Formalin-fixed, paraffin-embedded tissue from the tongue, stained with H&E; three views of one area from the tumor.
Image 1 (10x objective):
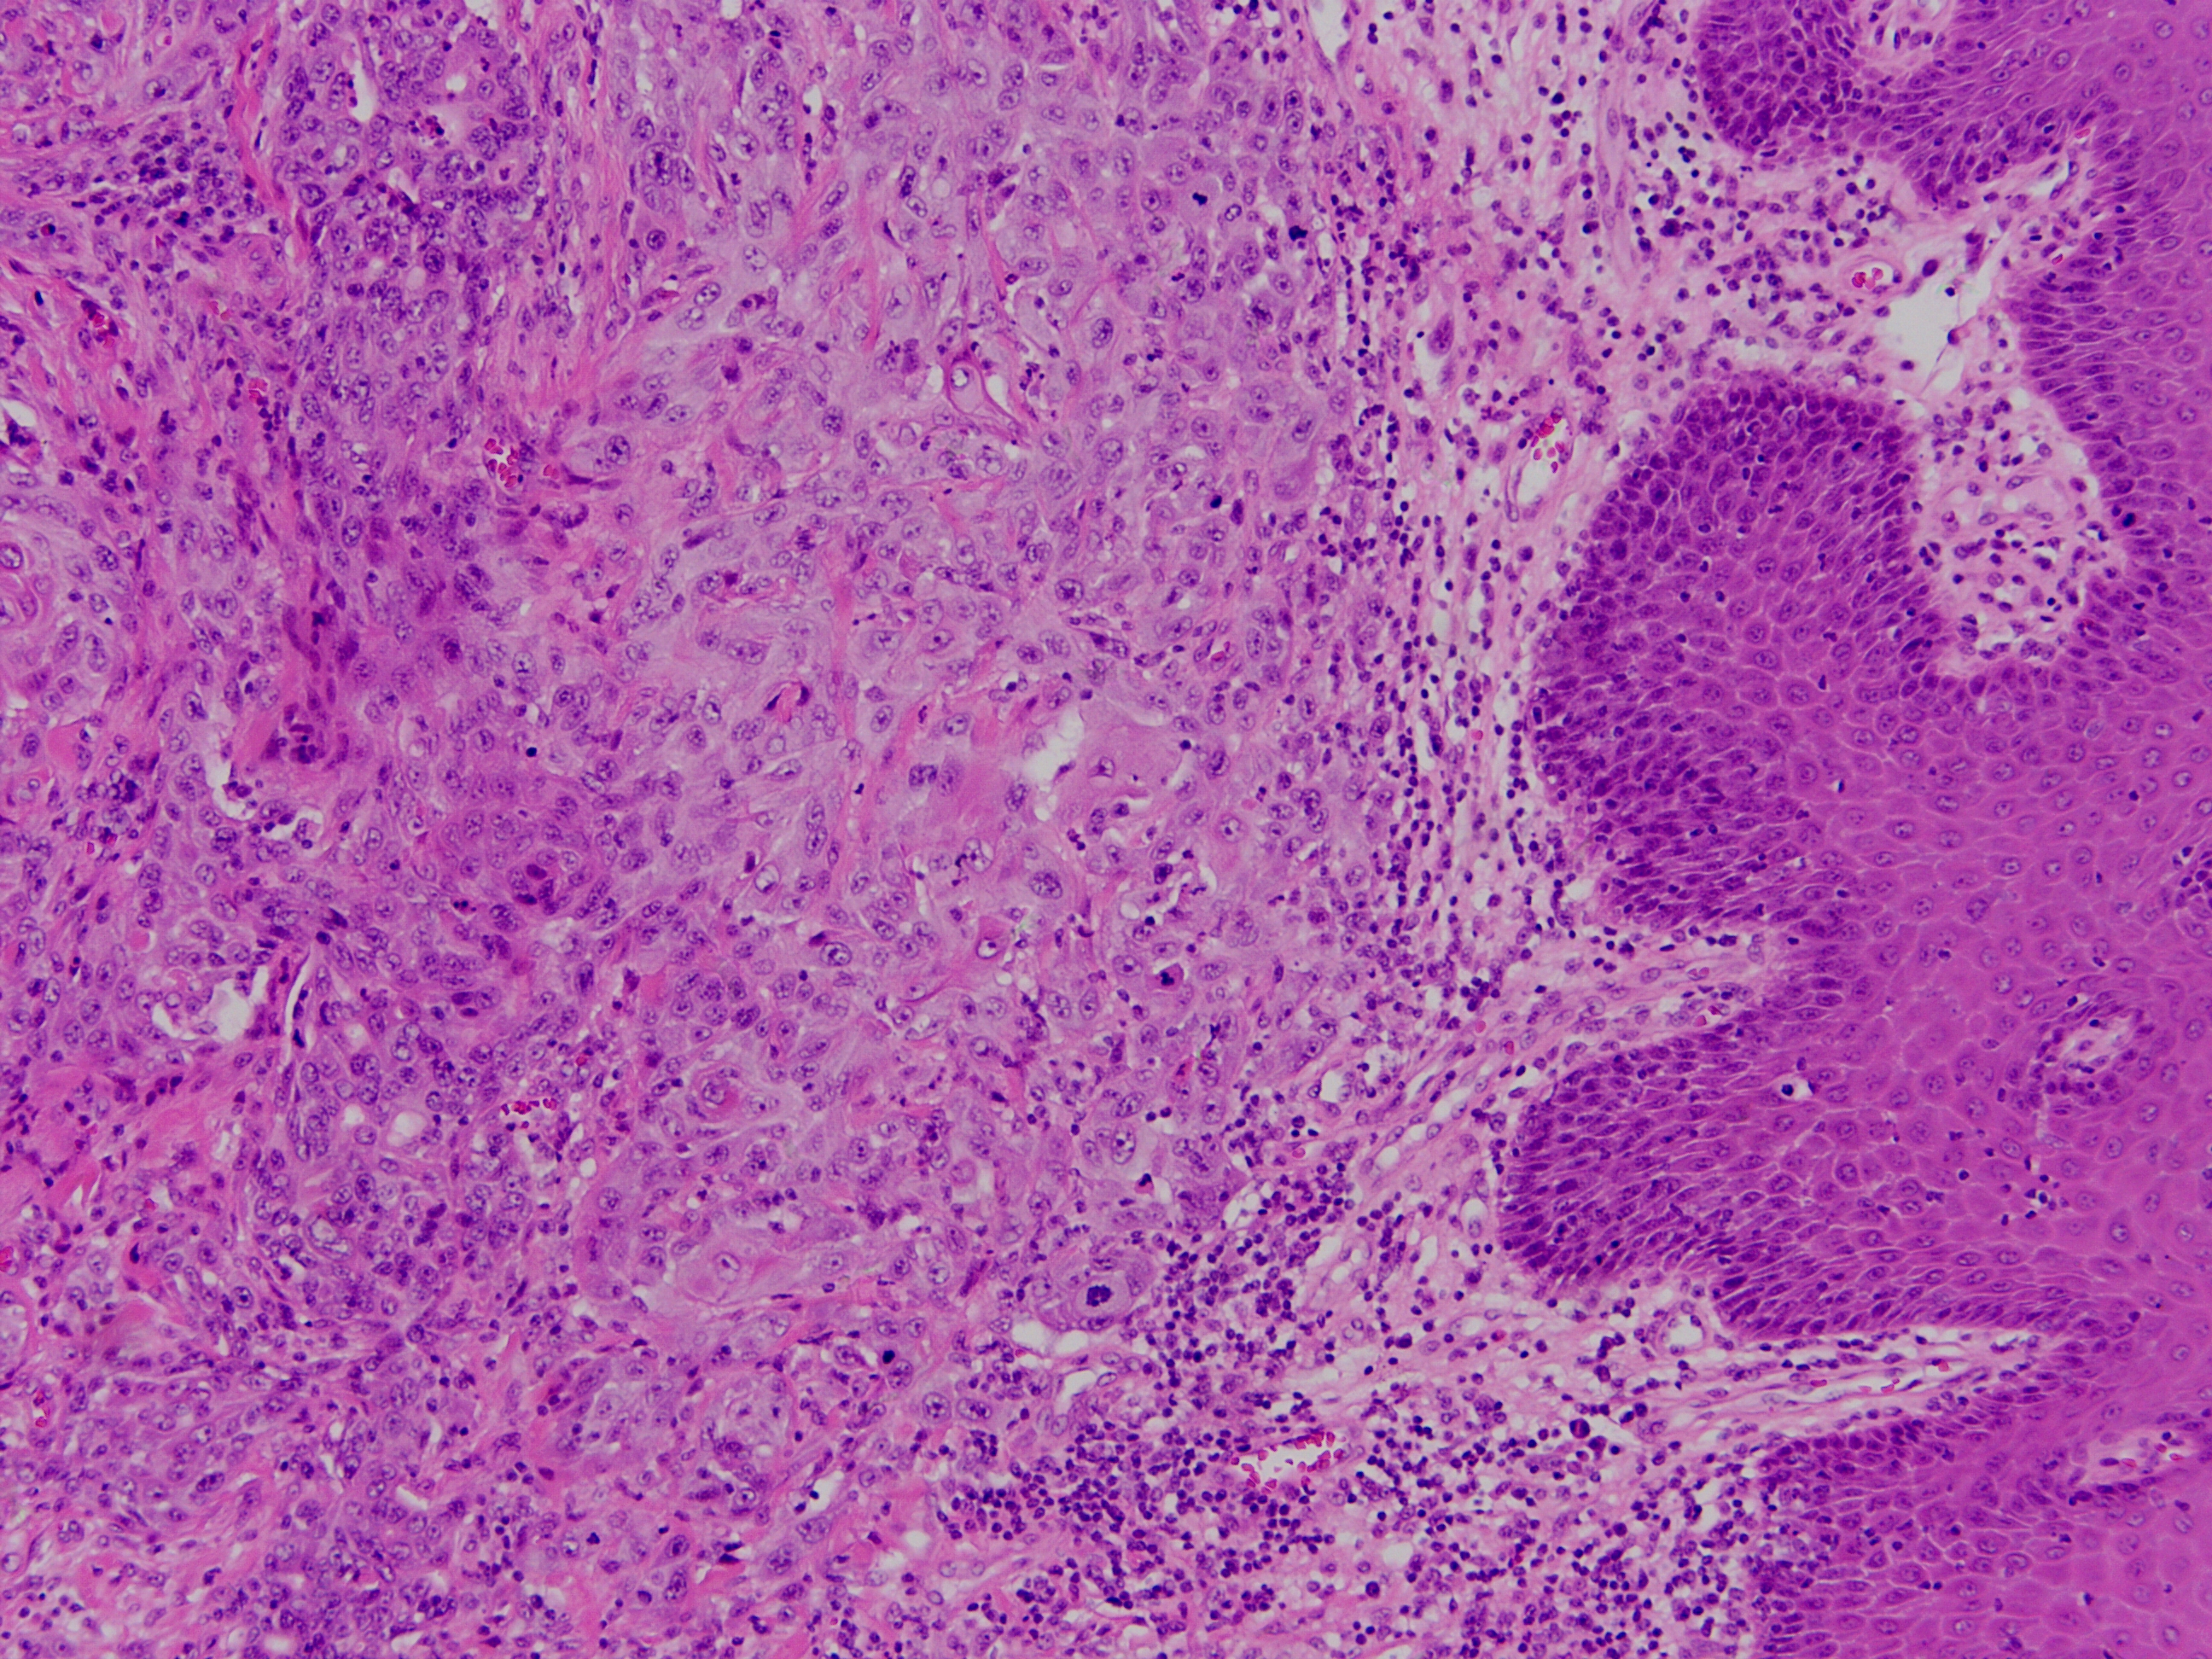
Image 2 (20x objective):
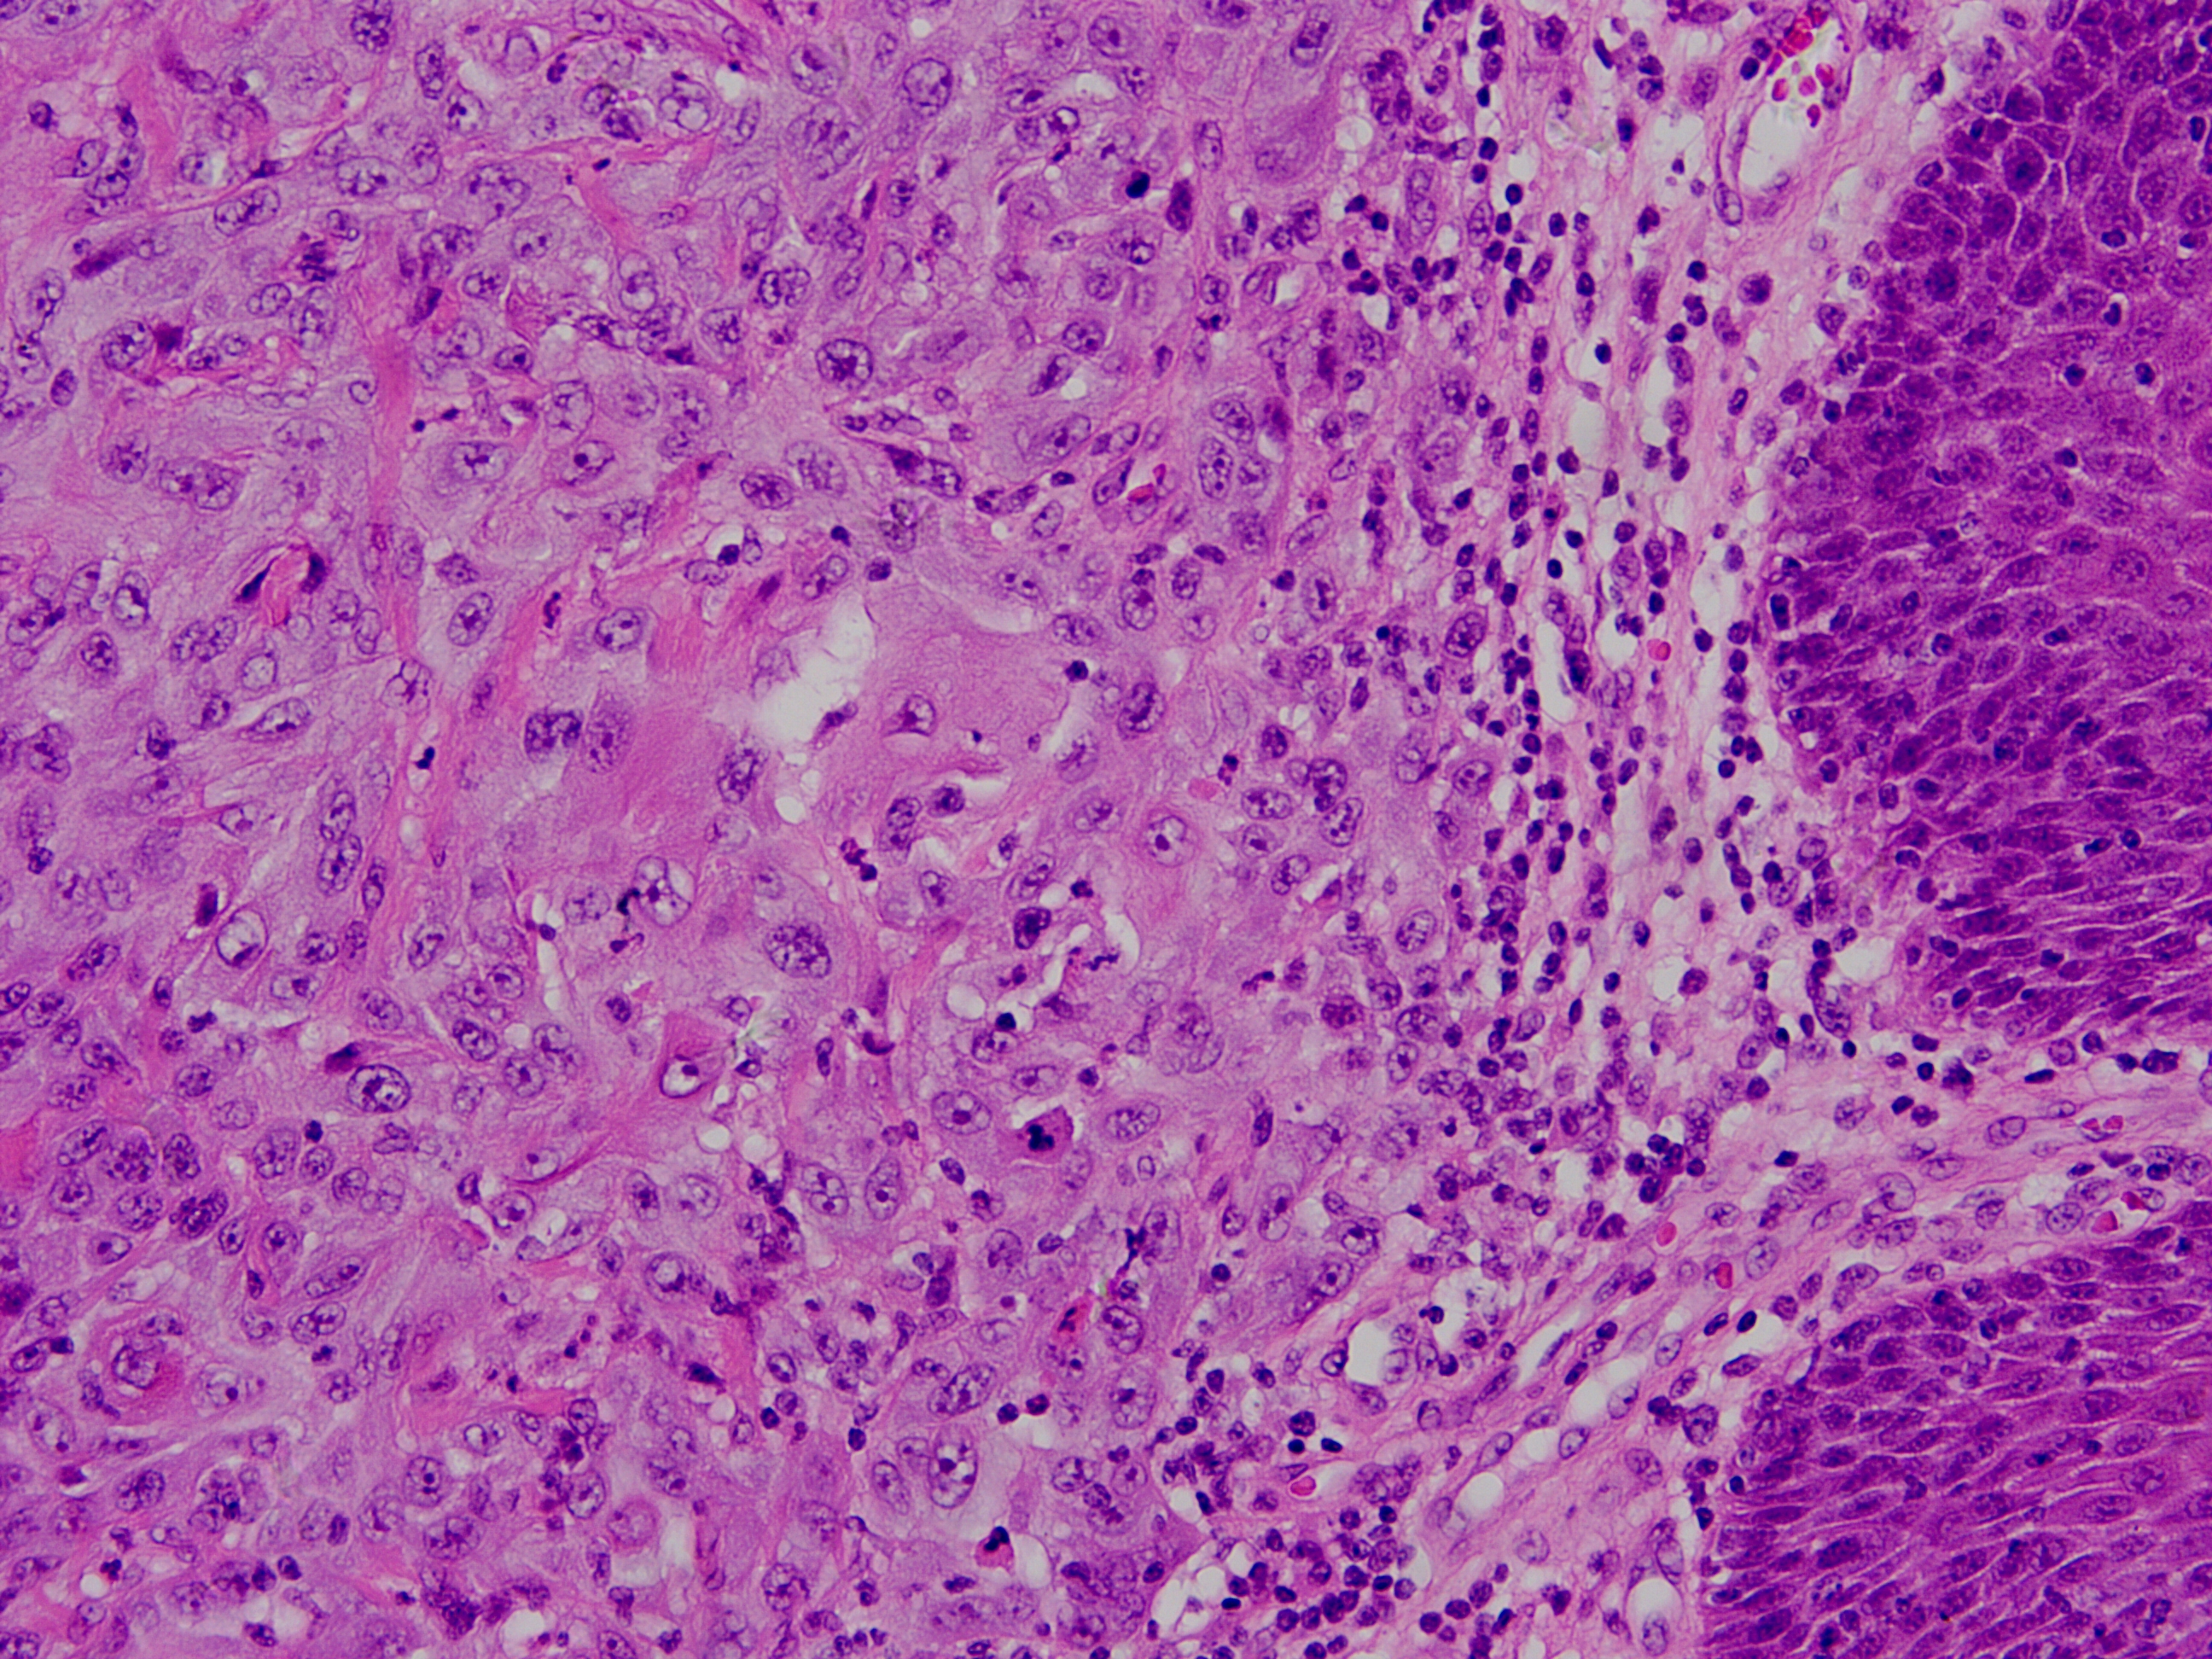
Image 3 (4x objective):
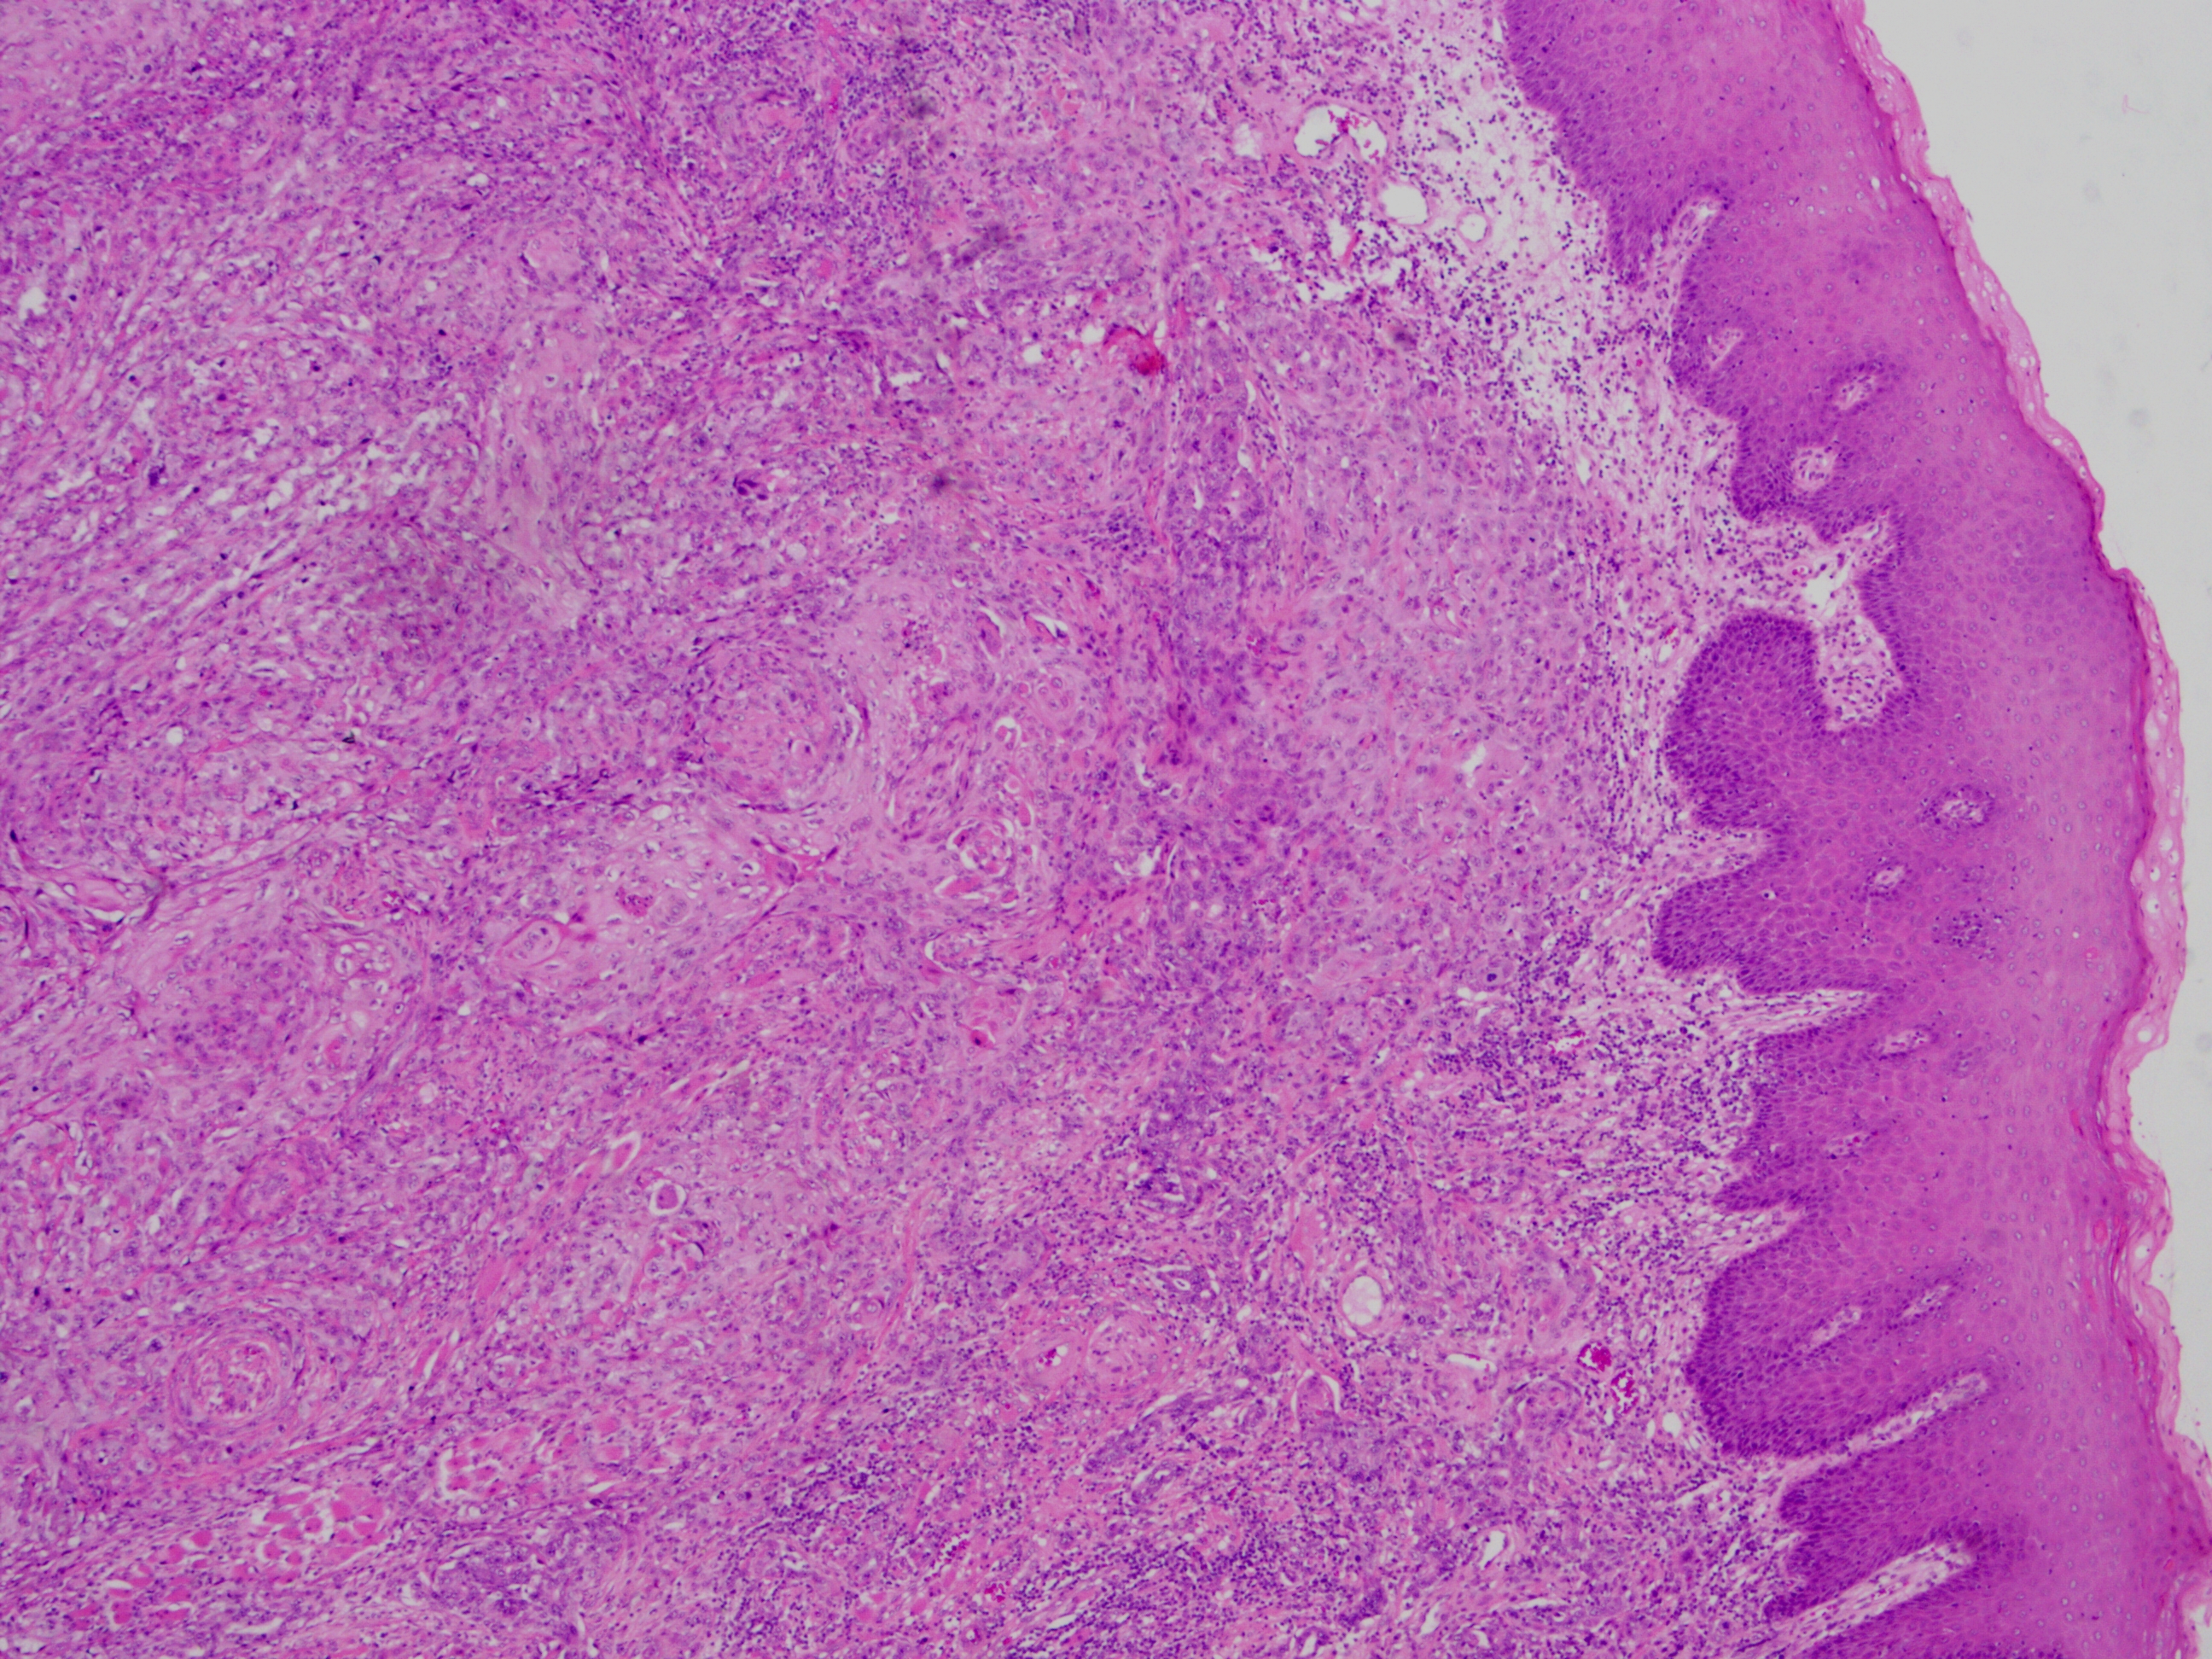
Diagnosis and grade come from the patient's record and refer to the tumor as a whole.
Pathology gave a diagnosis of squamous cell carcinoma (SCC), moderately differentiated.